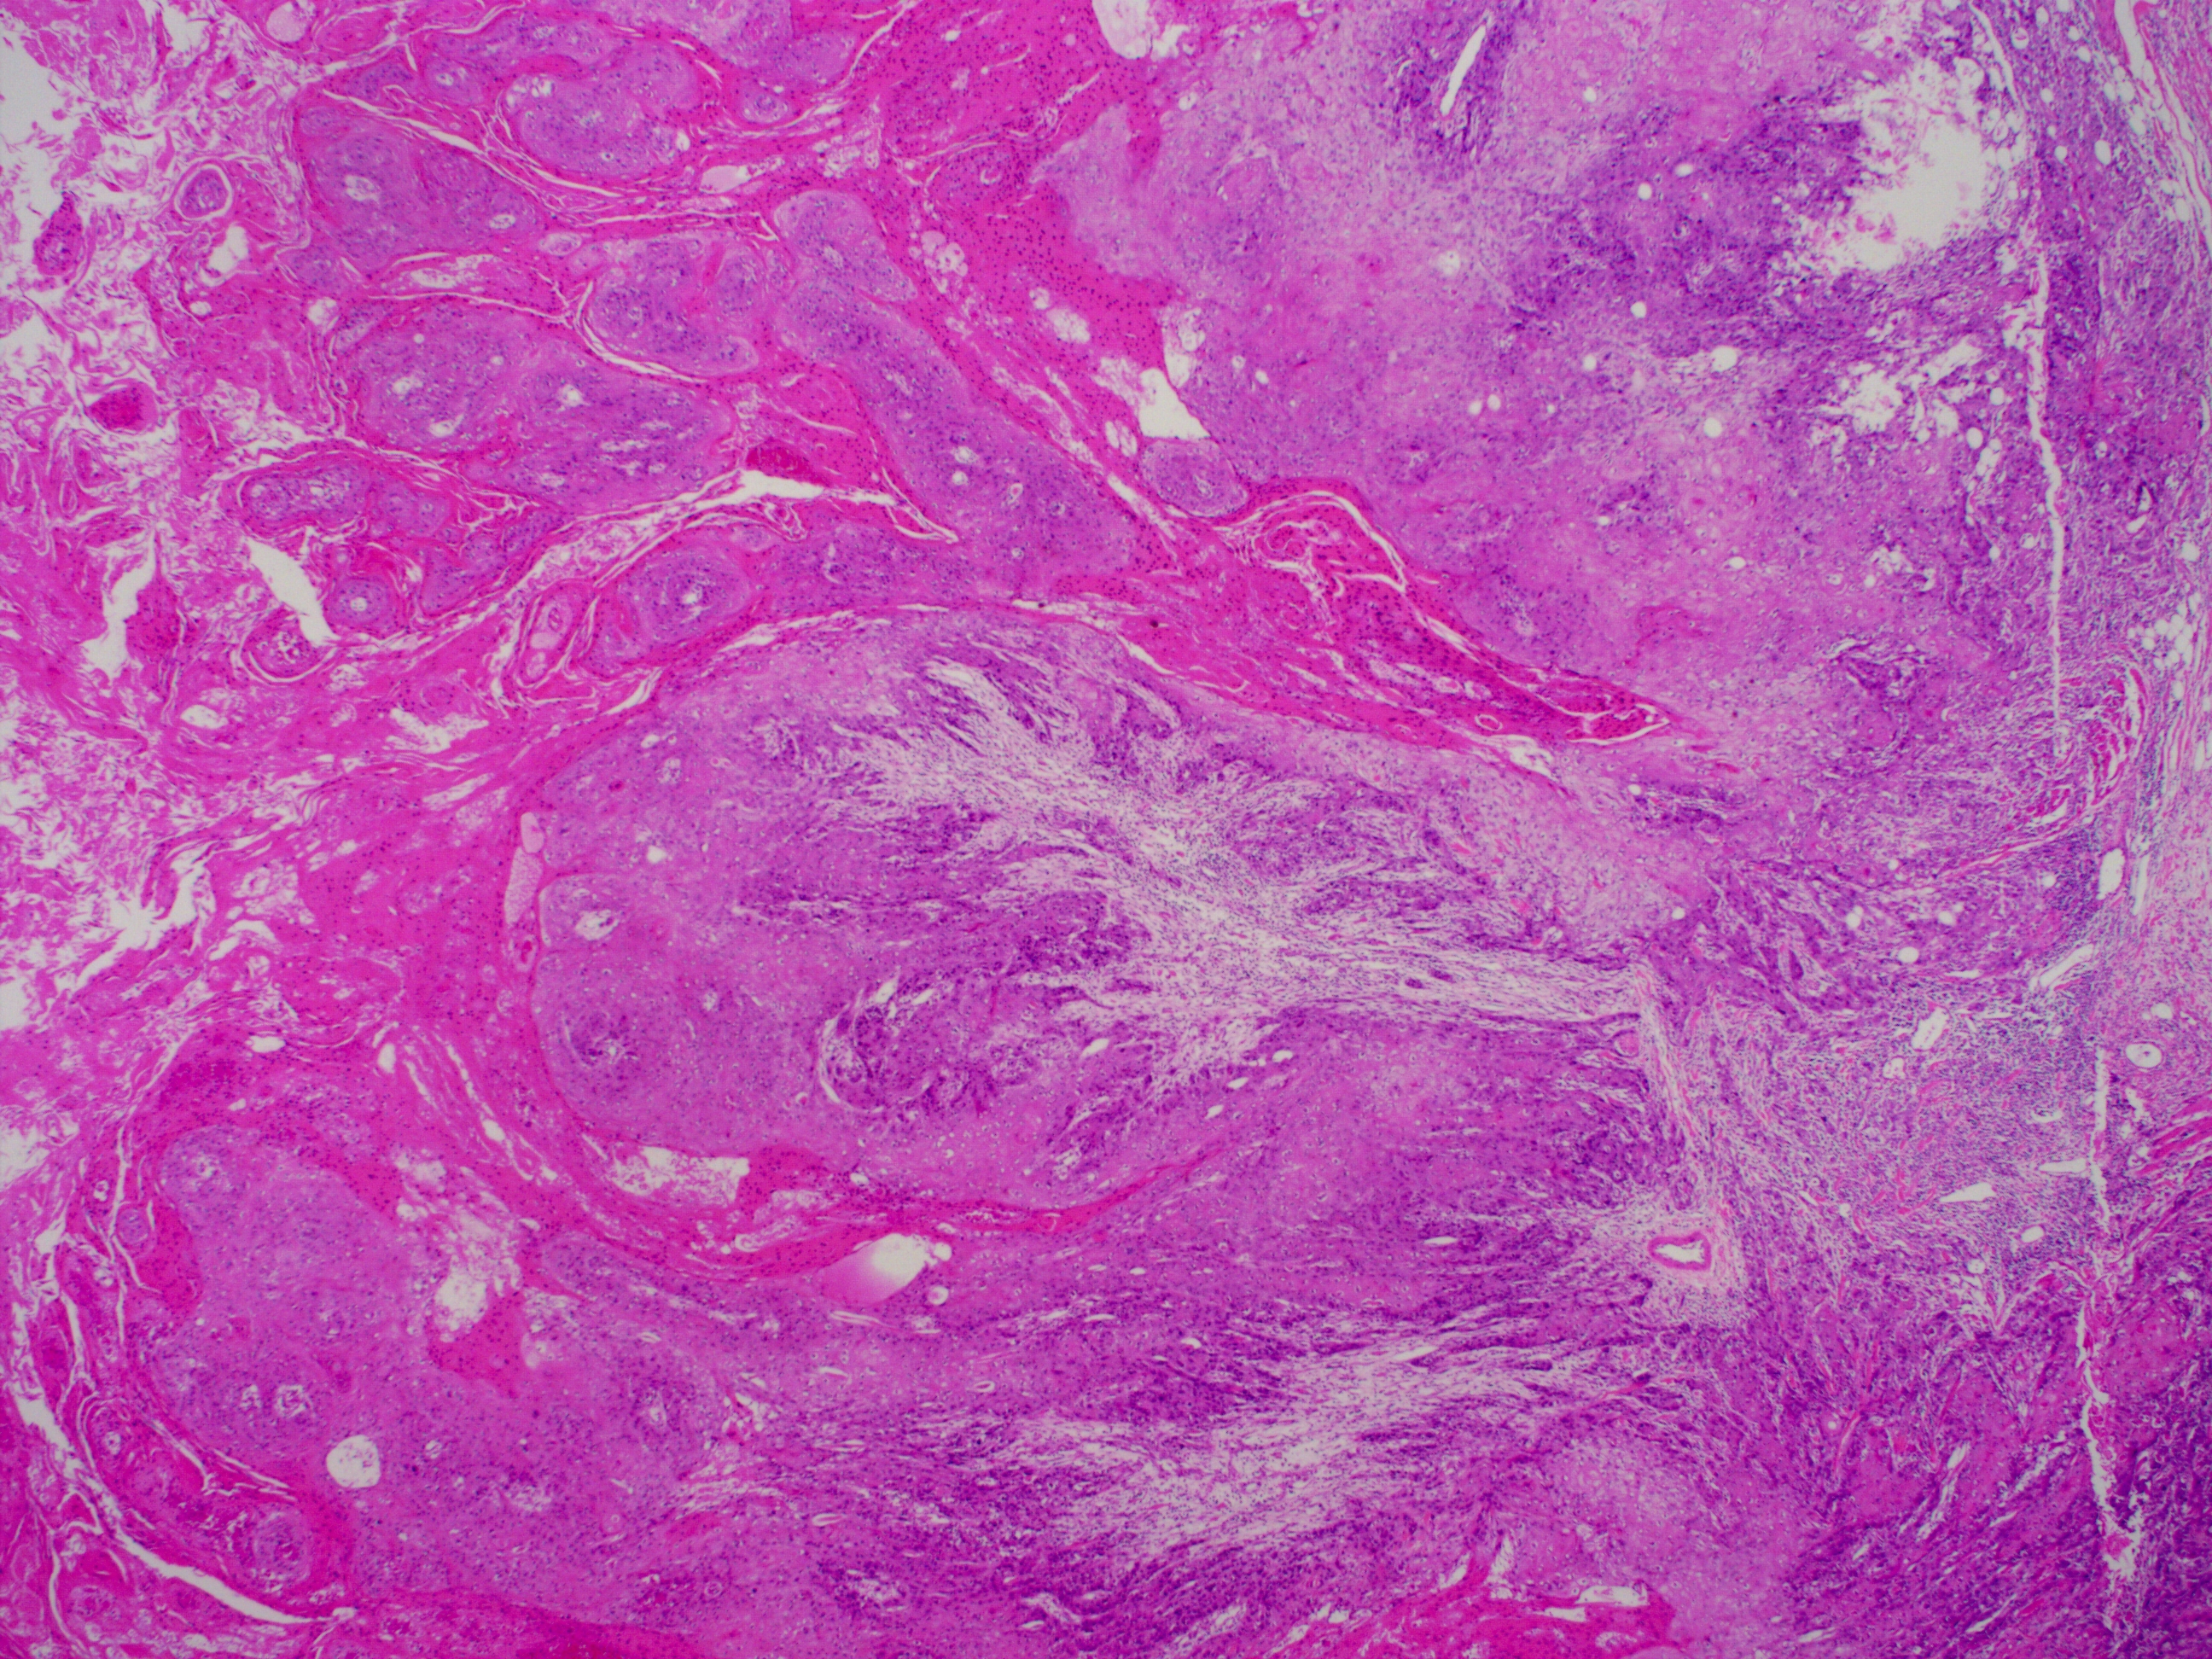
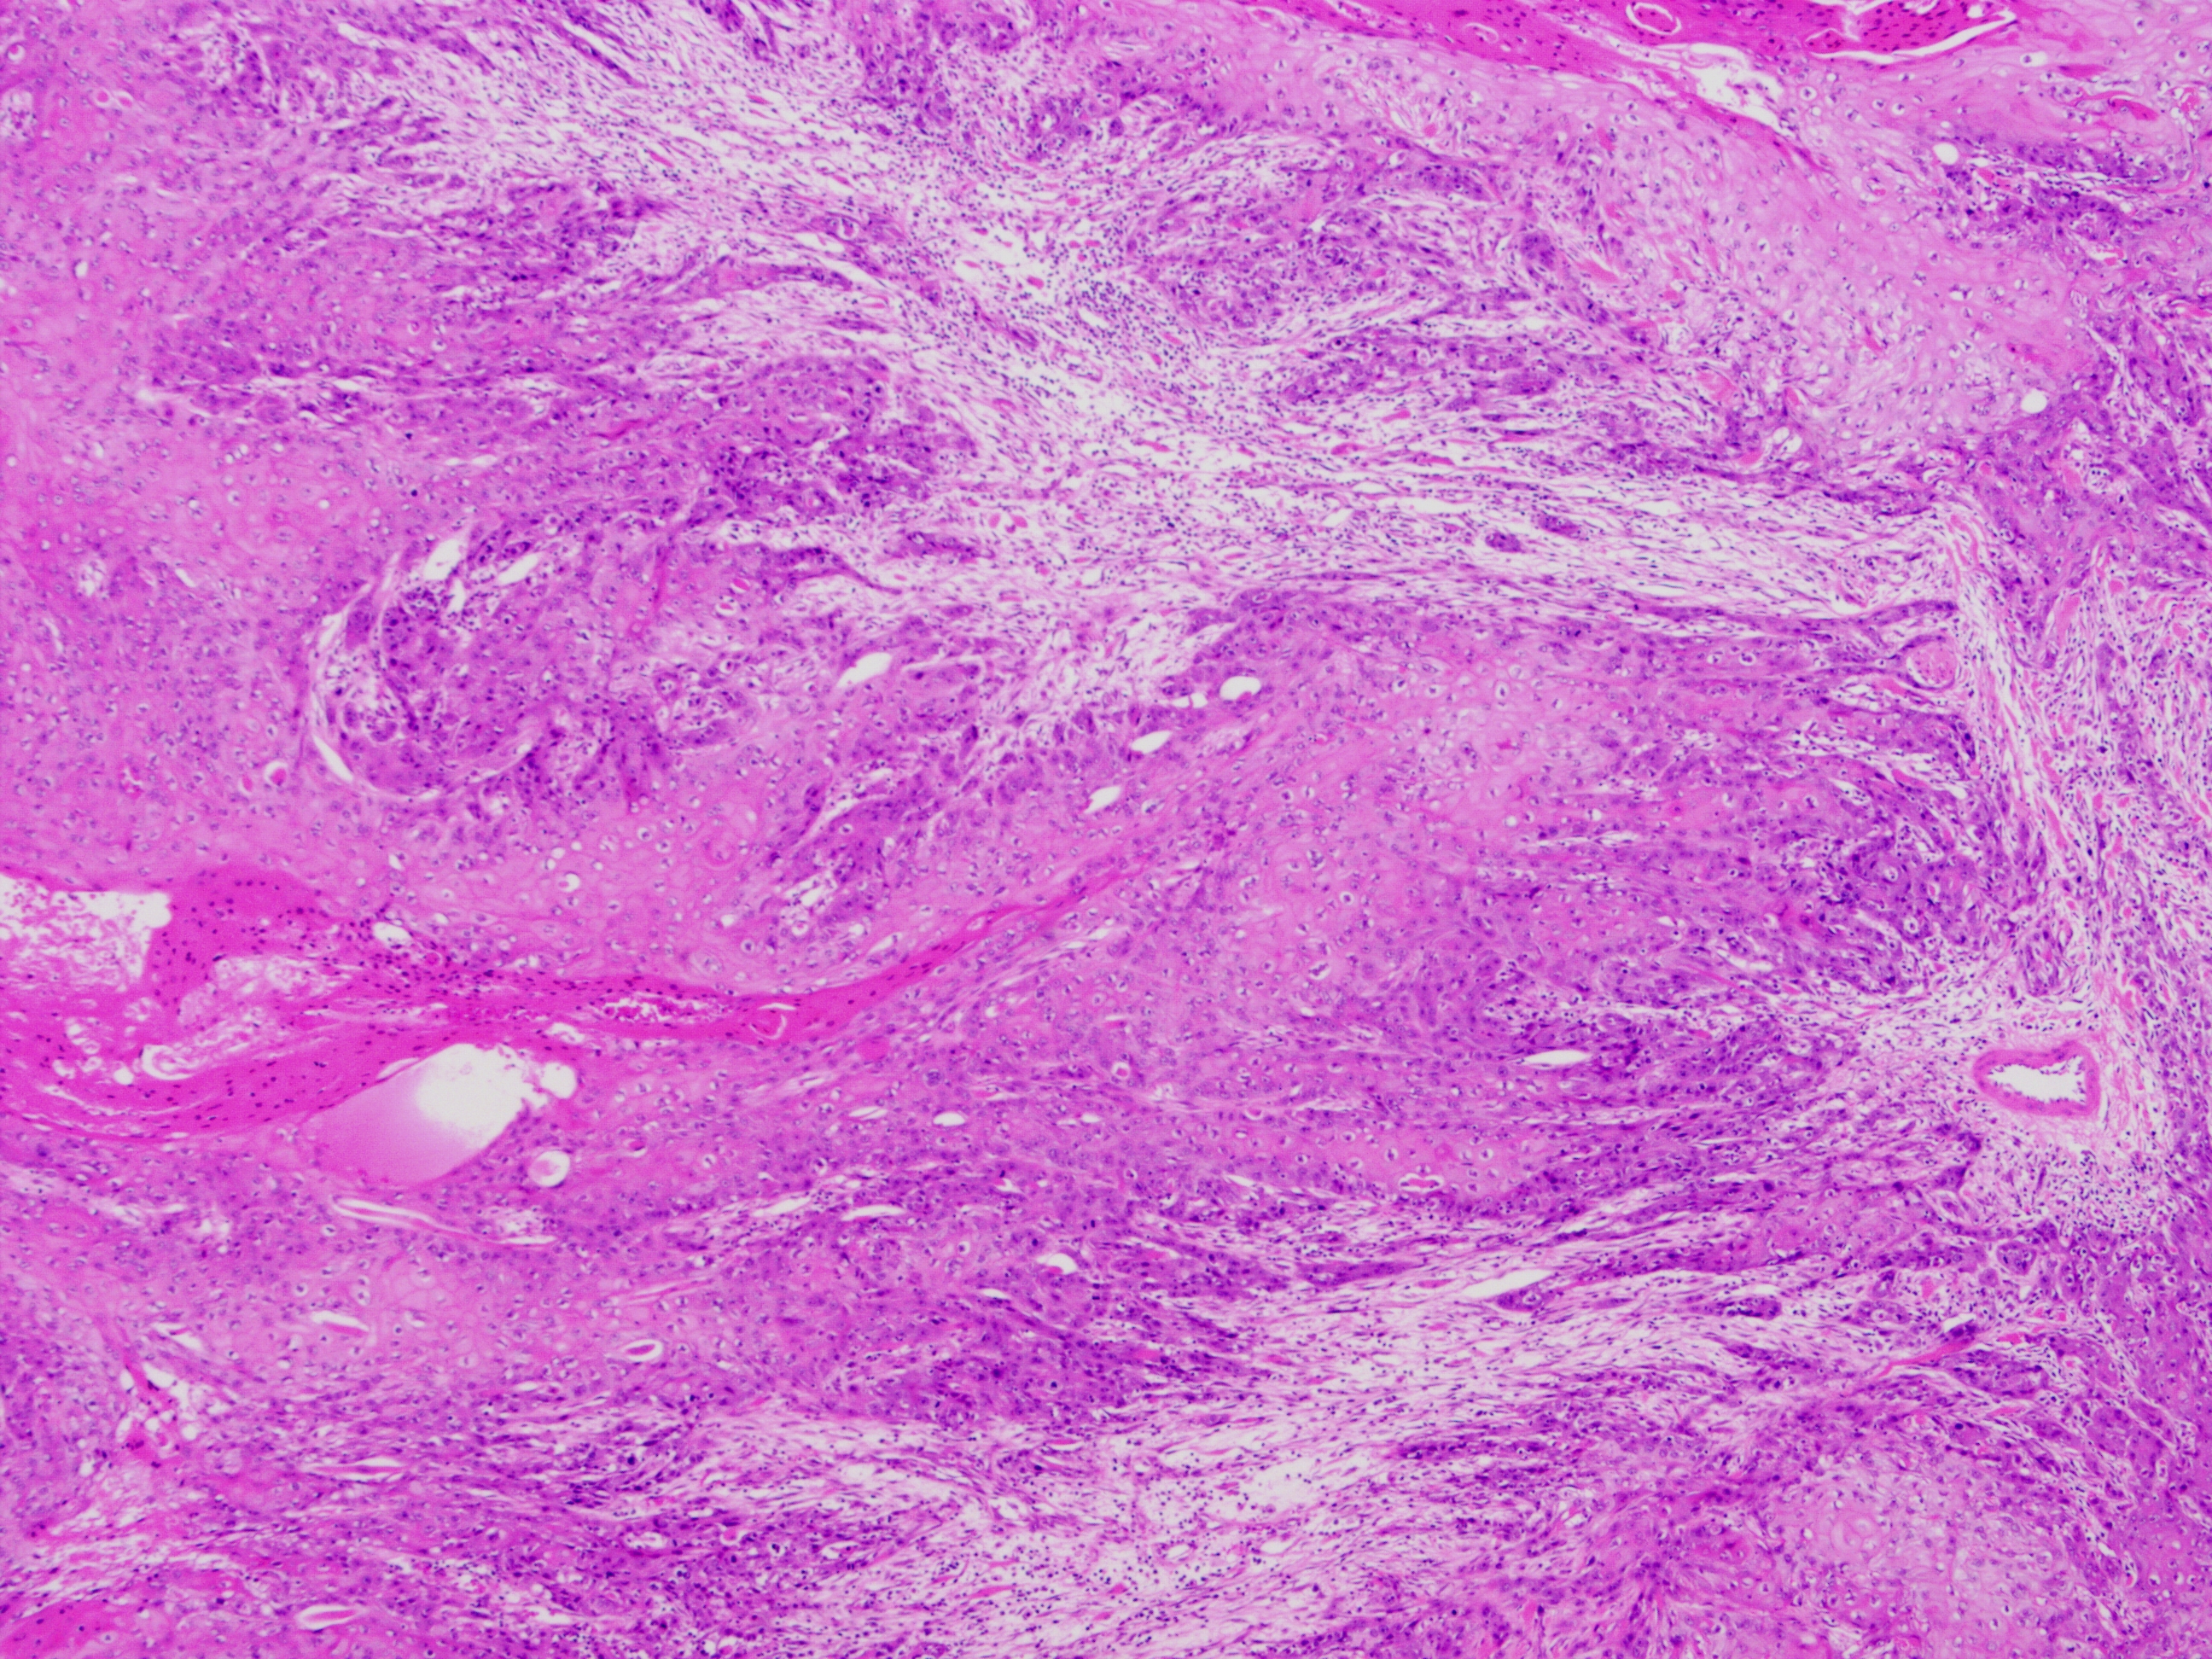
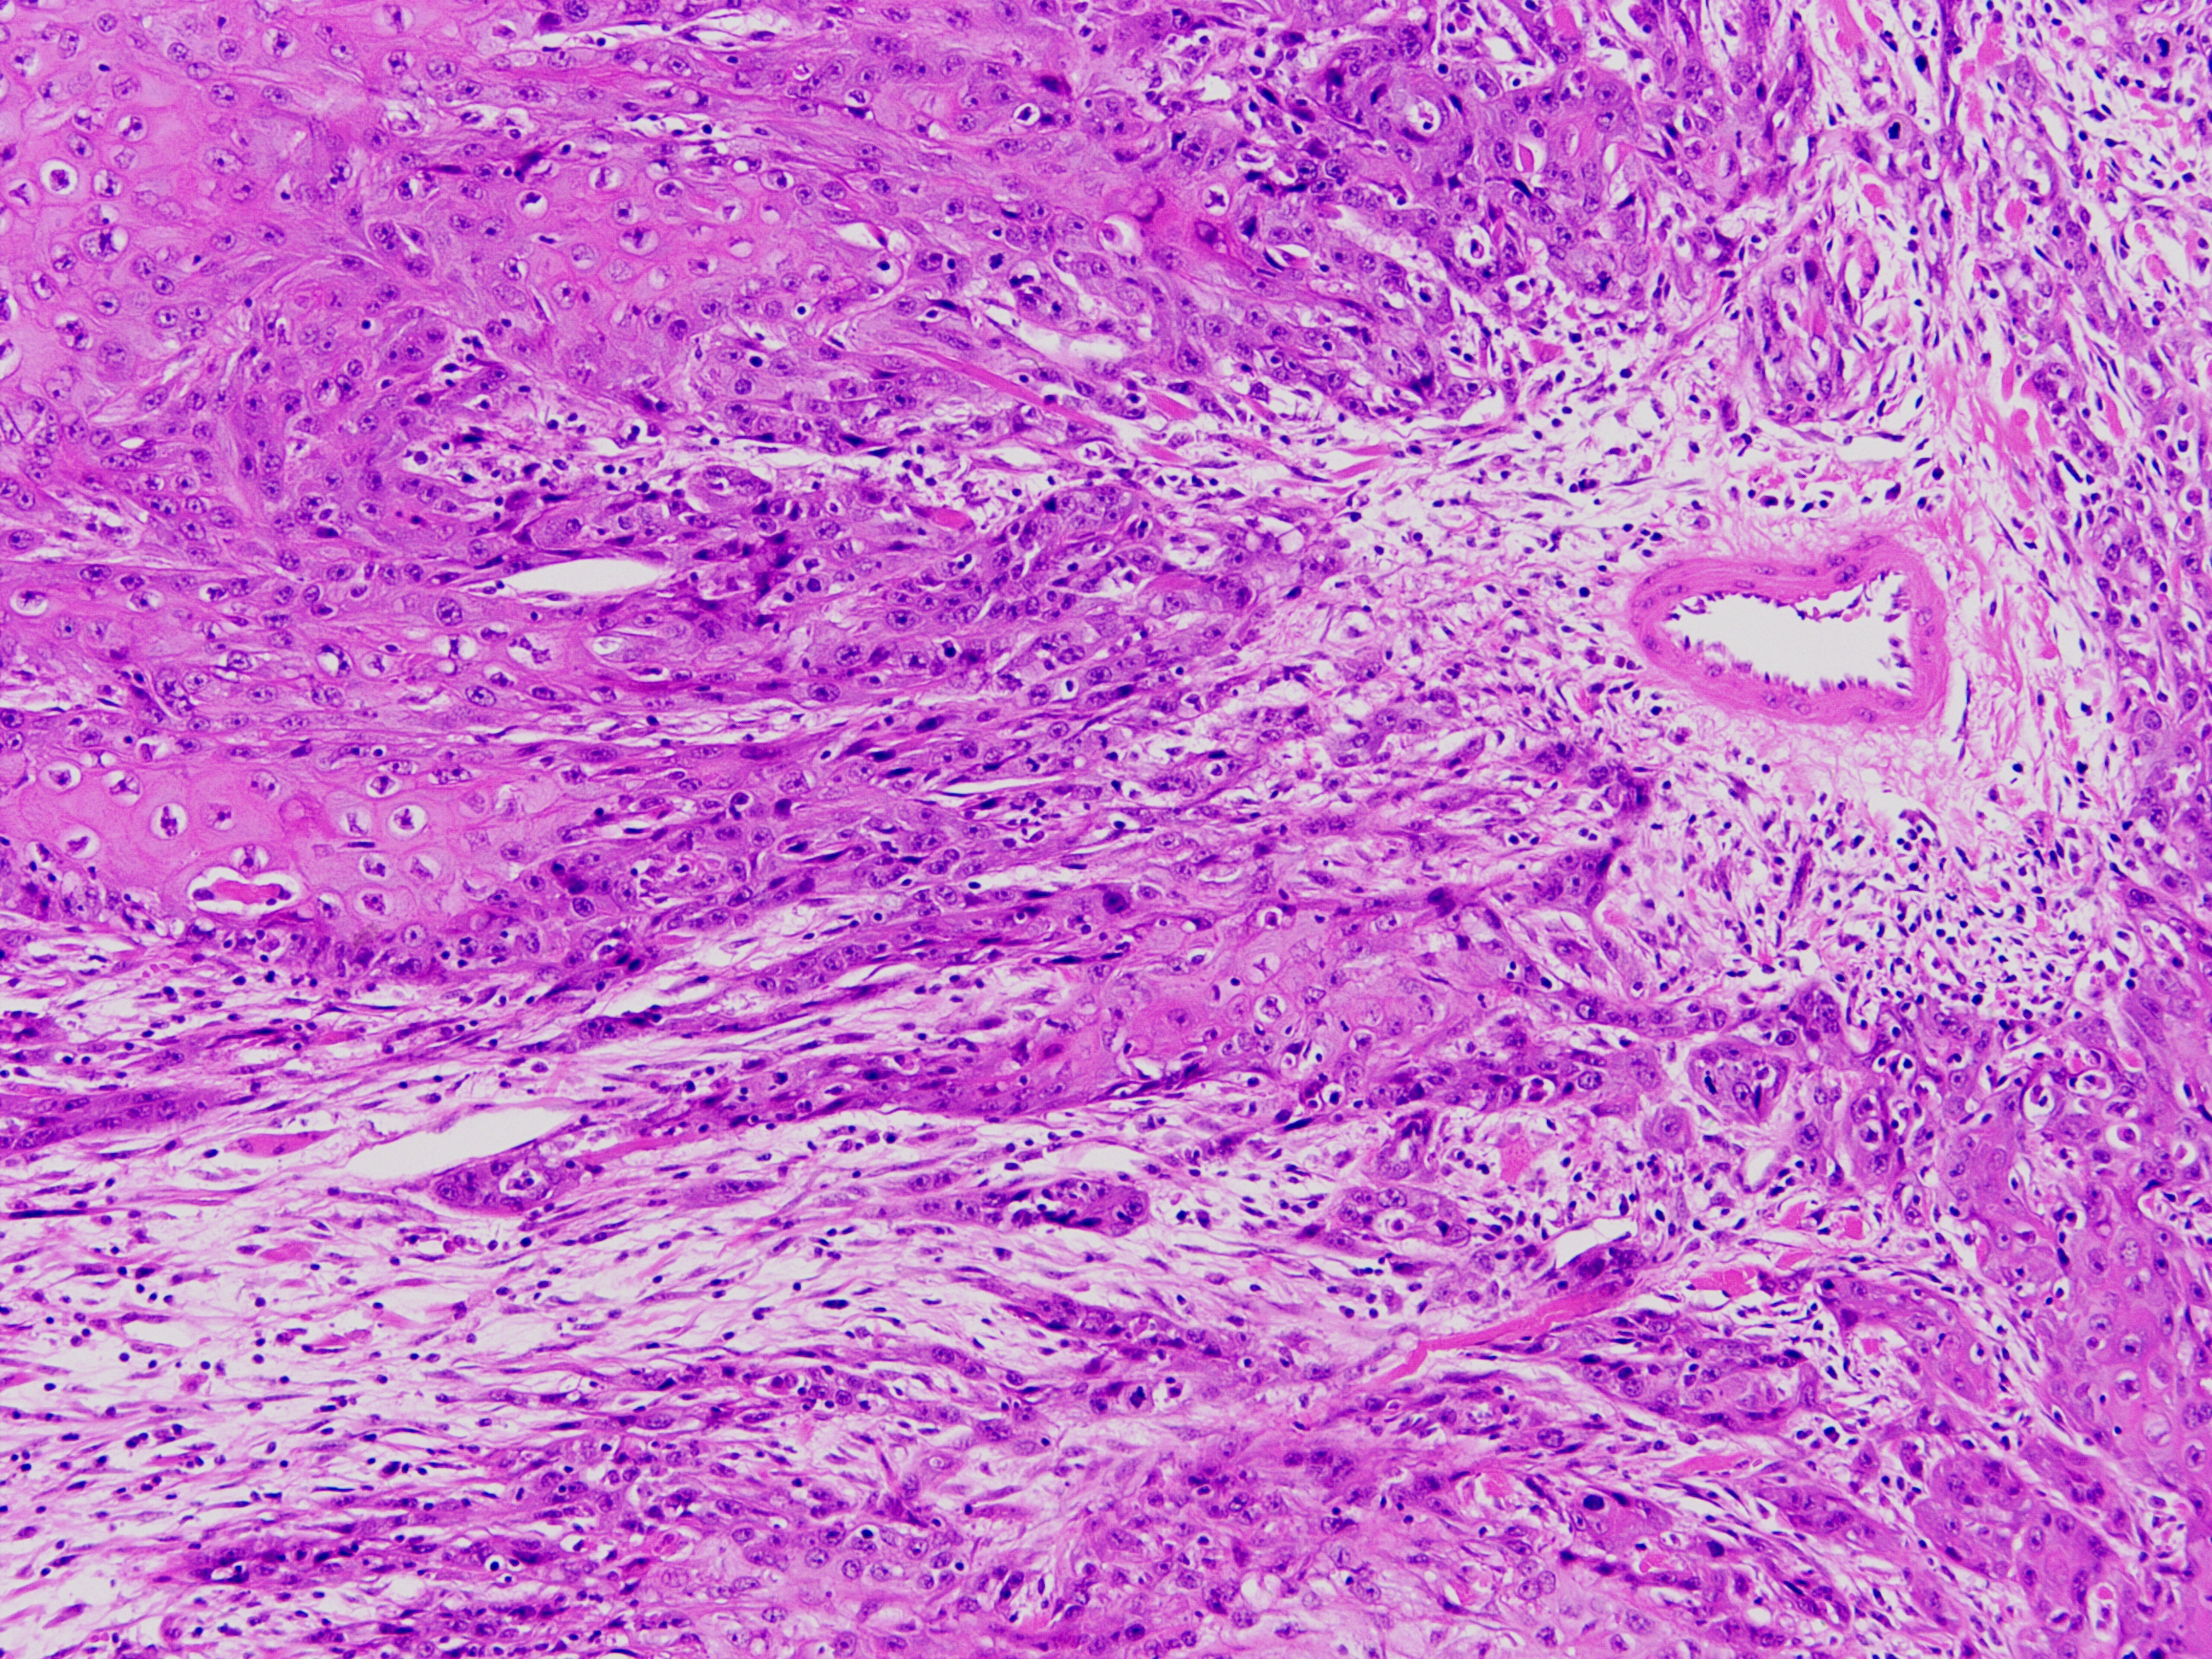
Formalin-fixed, paraffin-embedded tissue from the gingiva or jaw, stained with H&E; three microscope photos from the core of the tumor at total magnifications of 20×, 40× and 100×, in that order.
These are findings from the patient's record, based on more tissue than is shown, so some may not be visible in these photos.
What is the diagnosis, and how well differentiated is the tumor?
Well differentiated squamous cell carcinoma of the gingiva or jaw.
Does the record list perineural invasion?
No, none was recorded.
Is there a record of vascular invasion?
No, none was recorded.
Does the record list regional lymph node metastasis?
Yes, this was recorded.
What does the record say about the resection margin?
Negative.